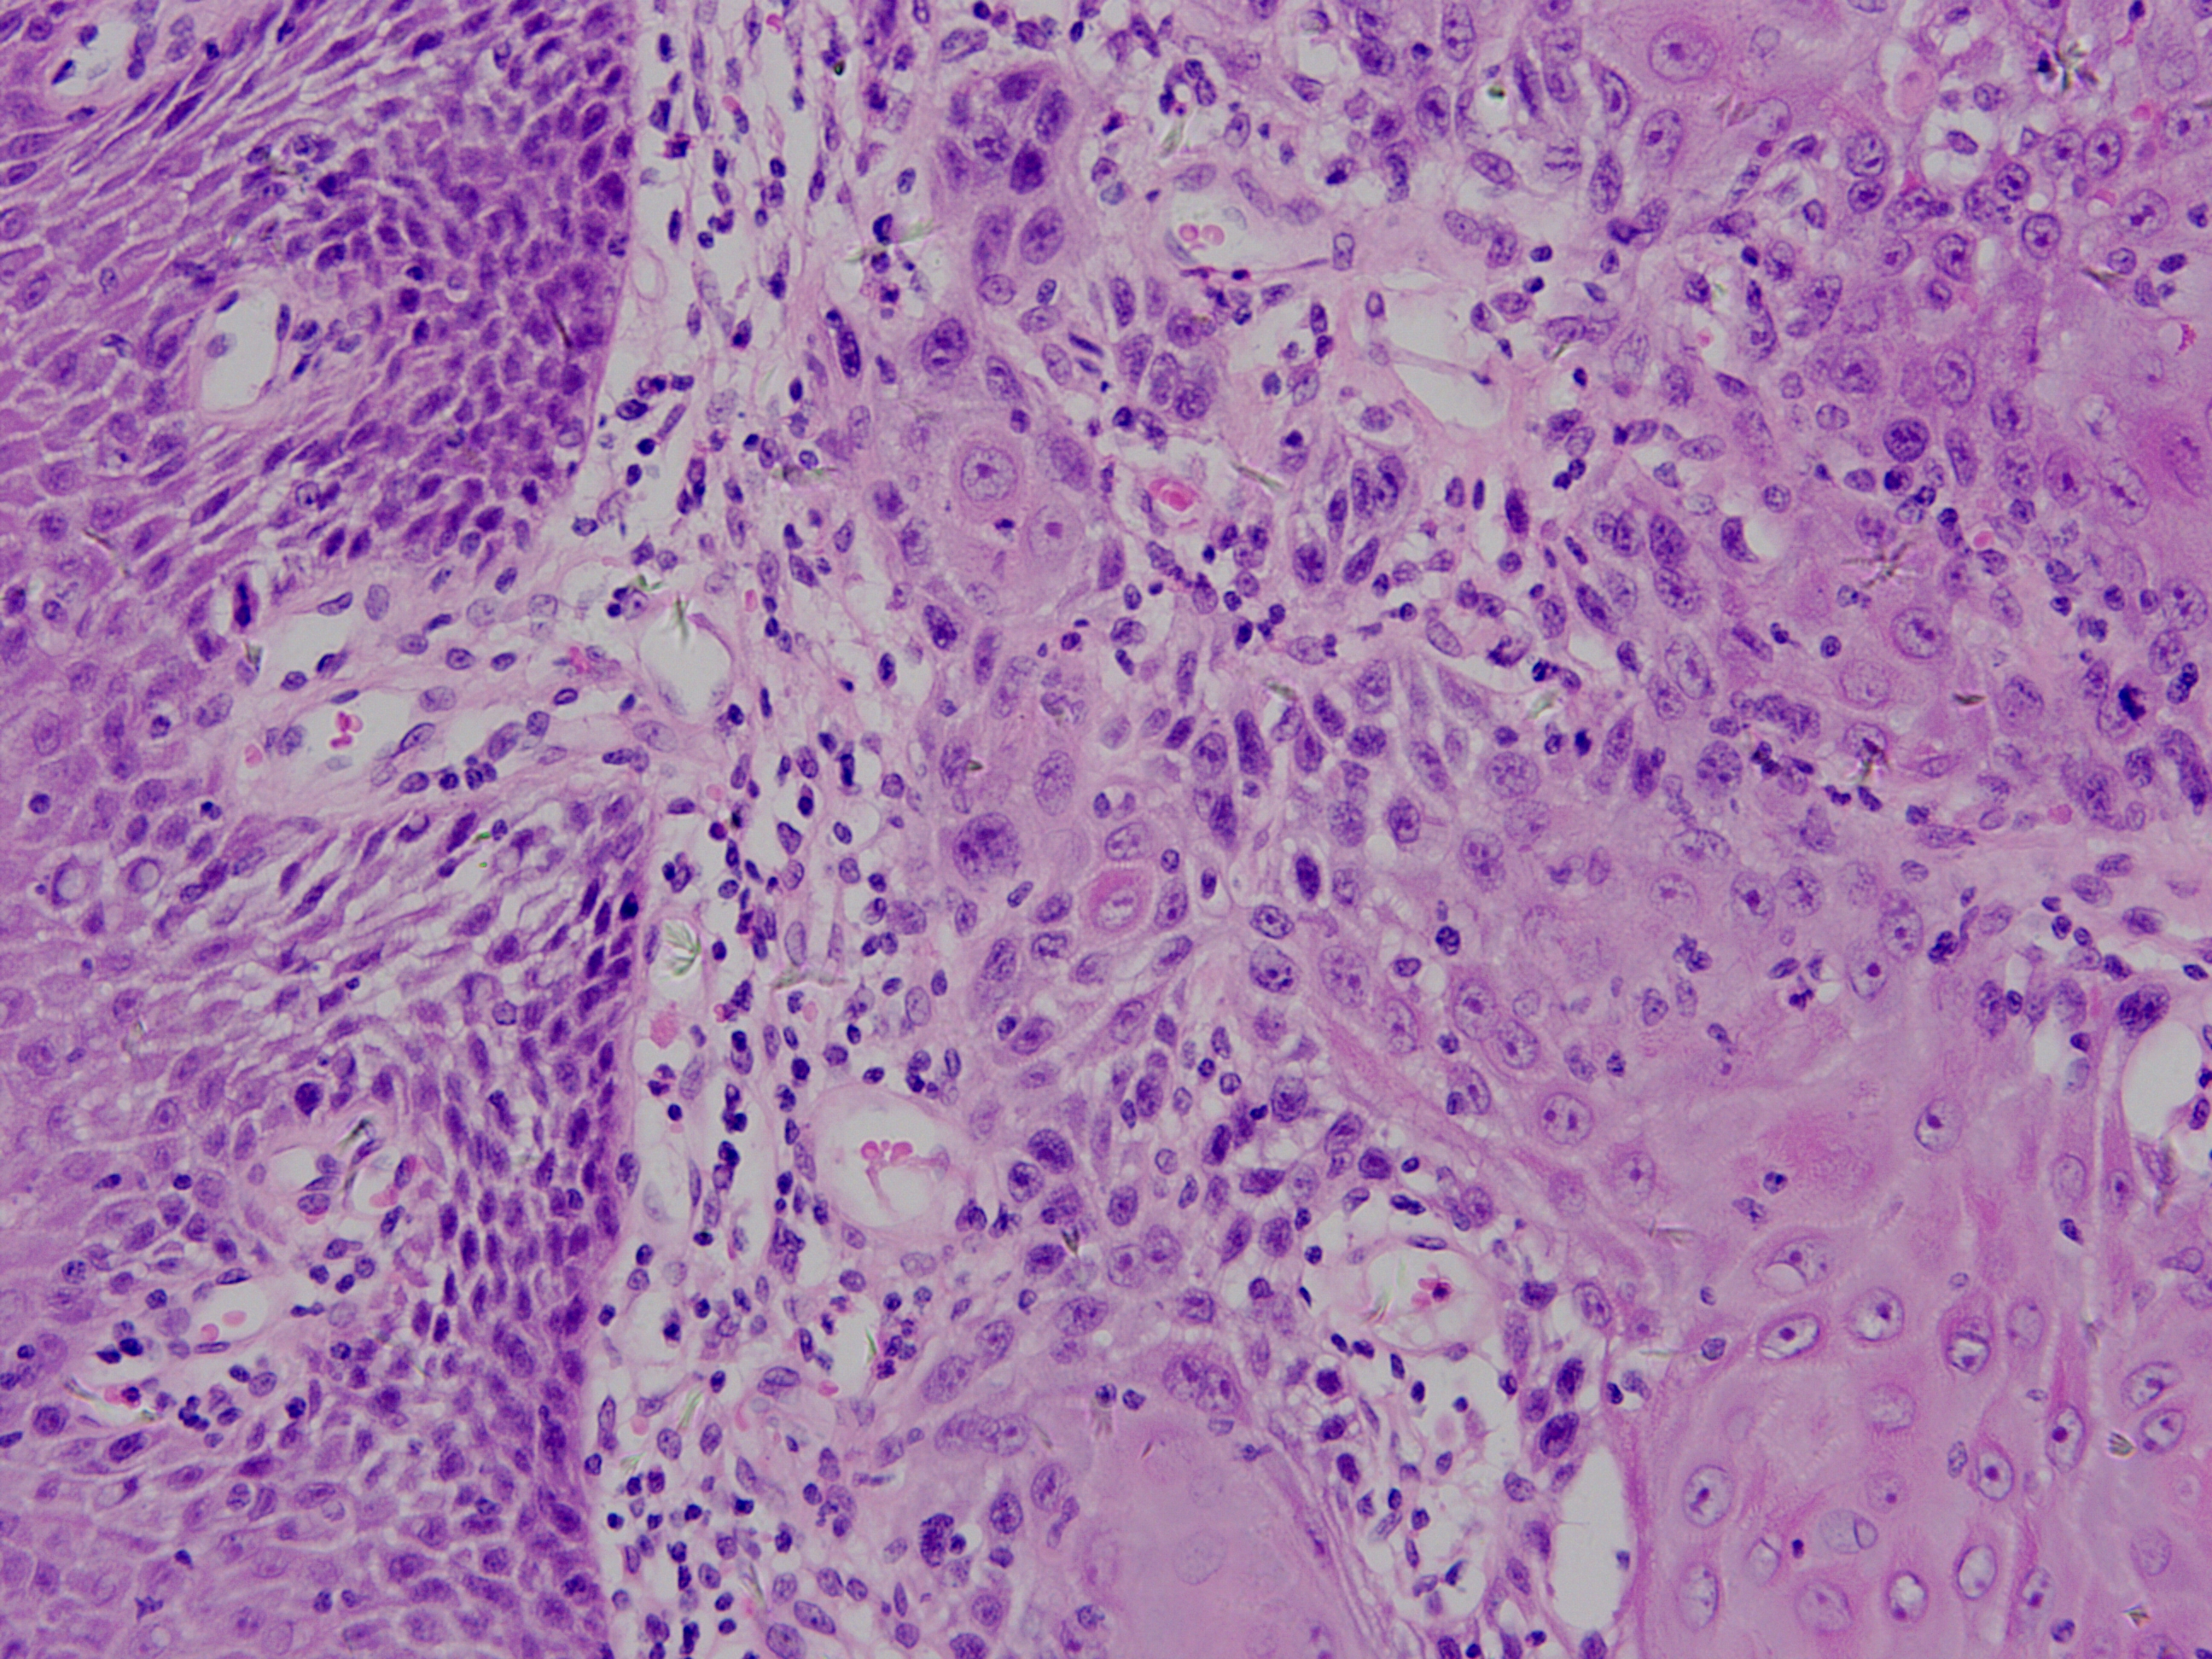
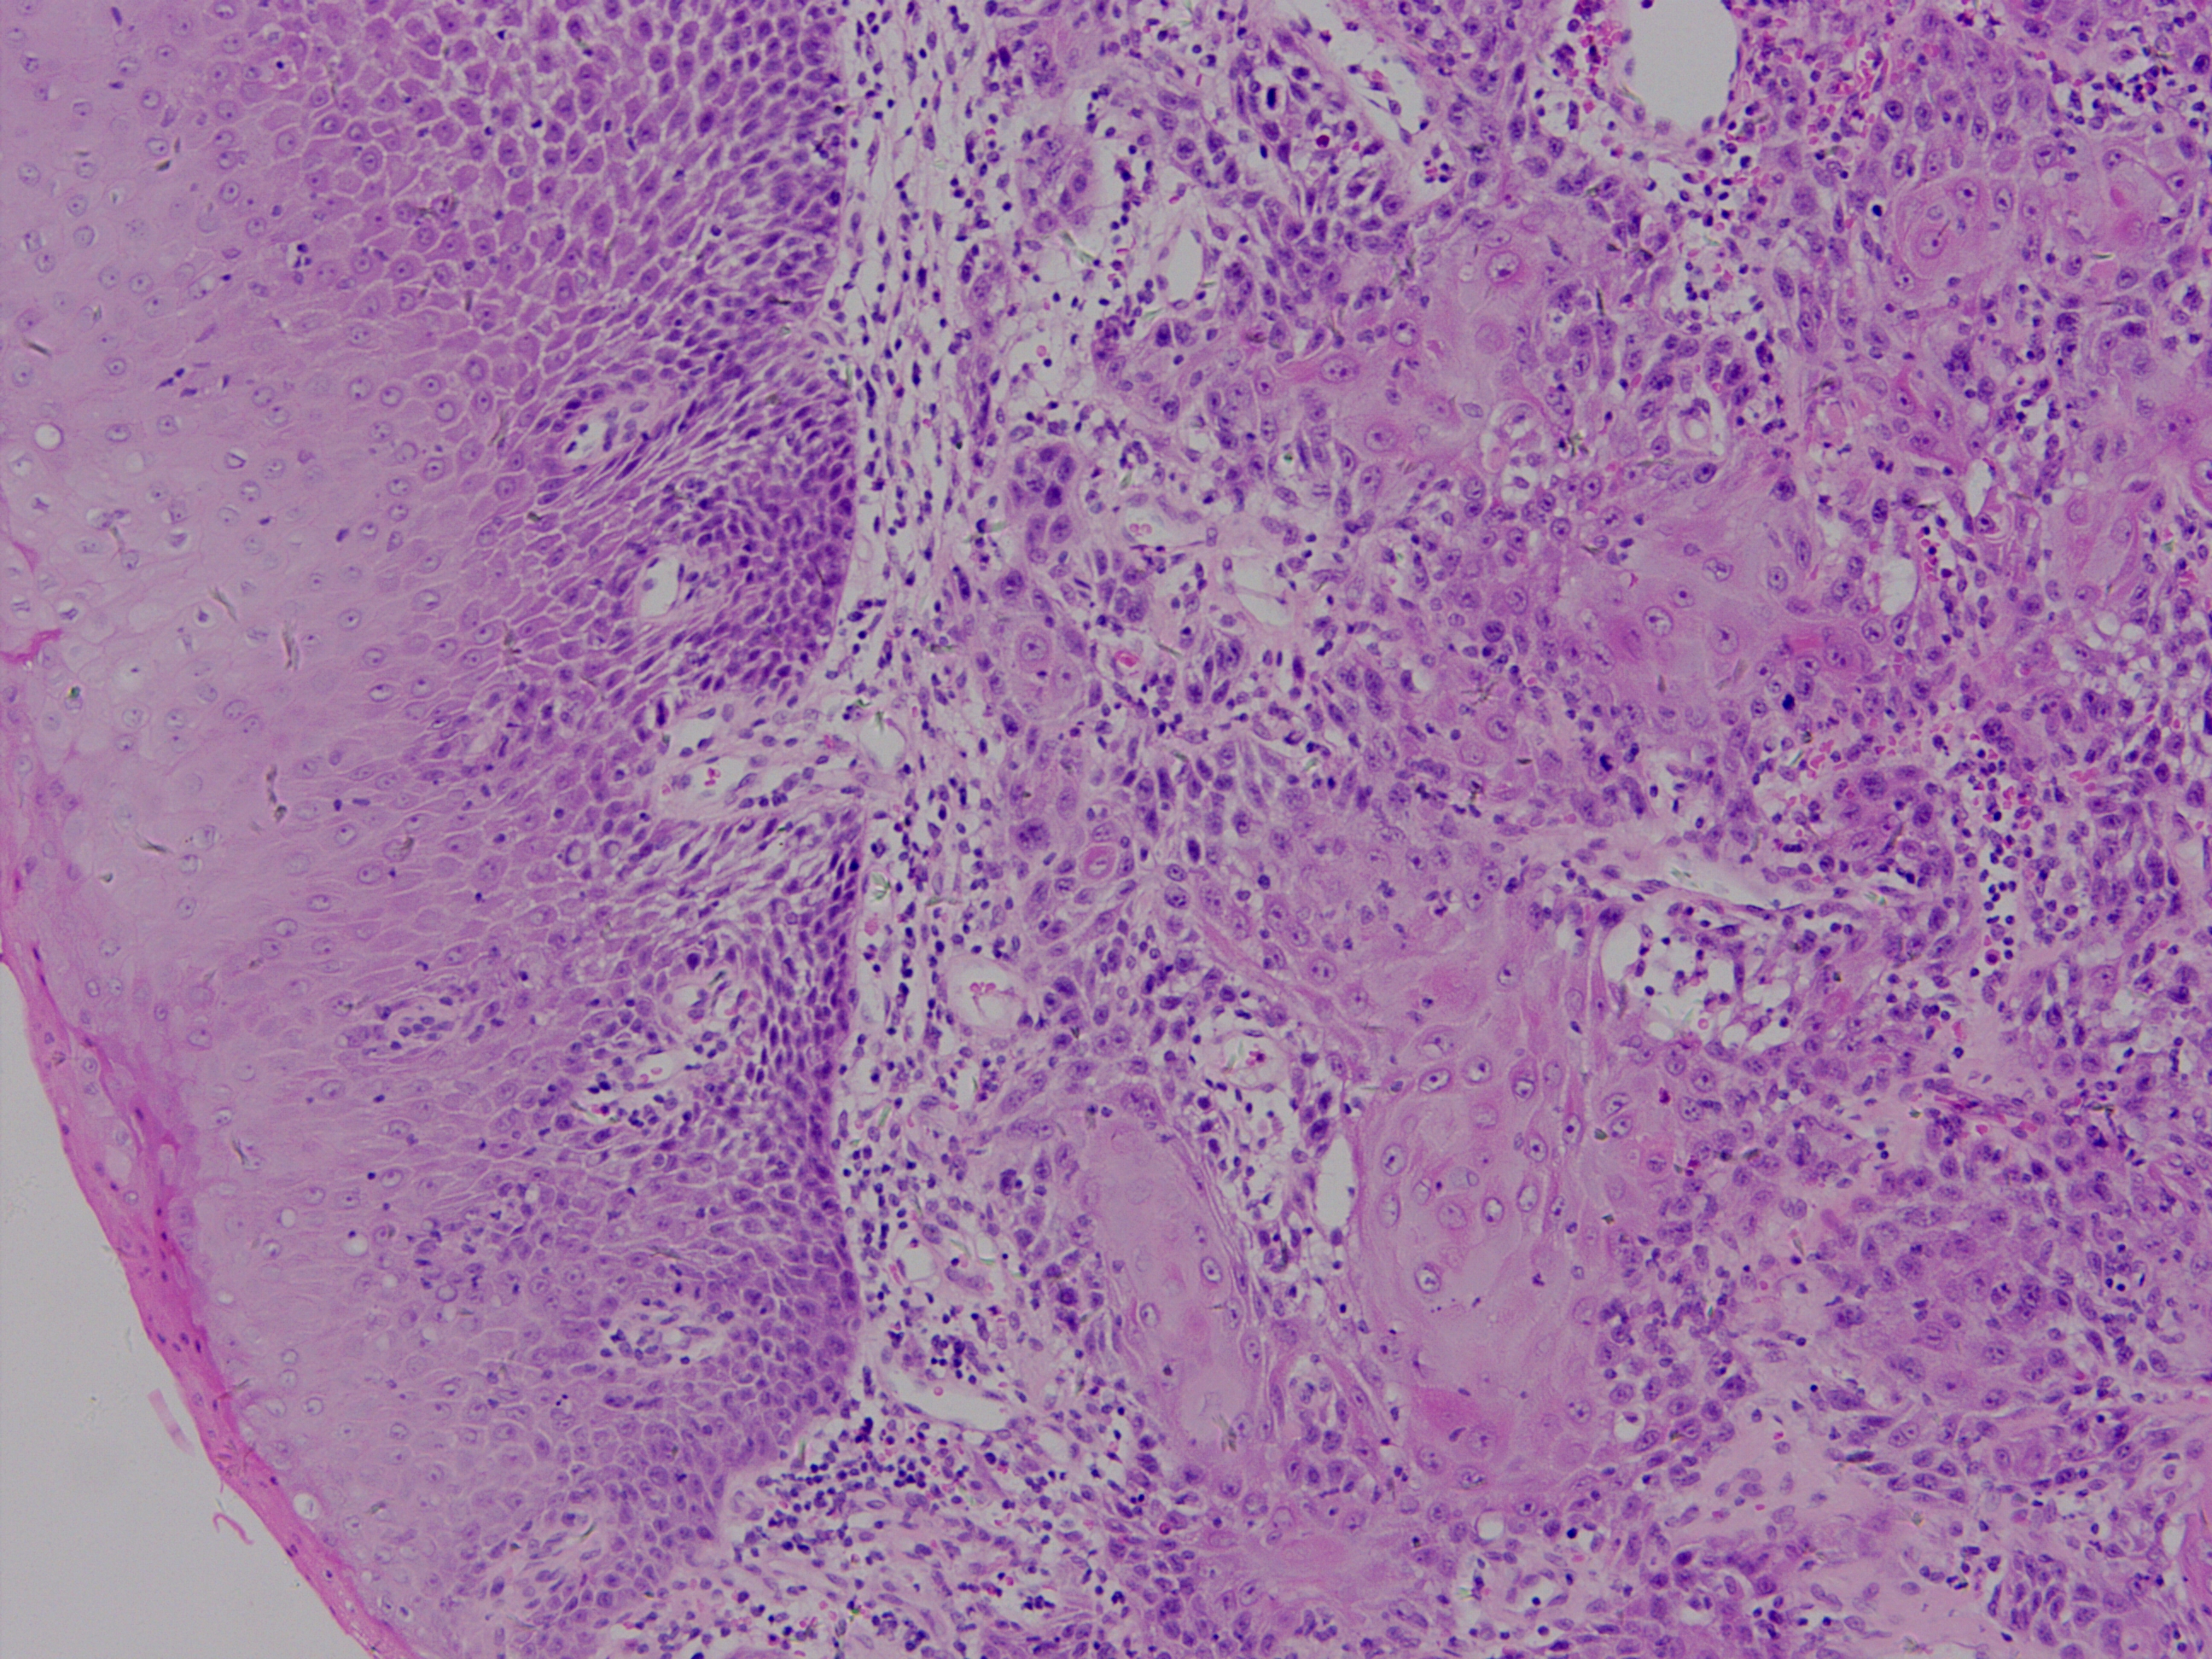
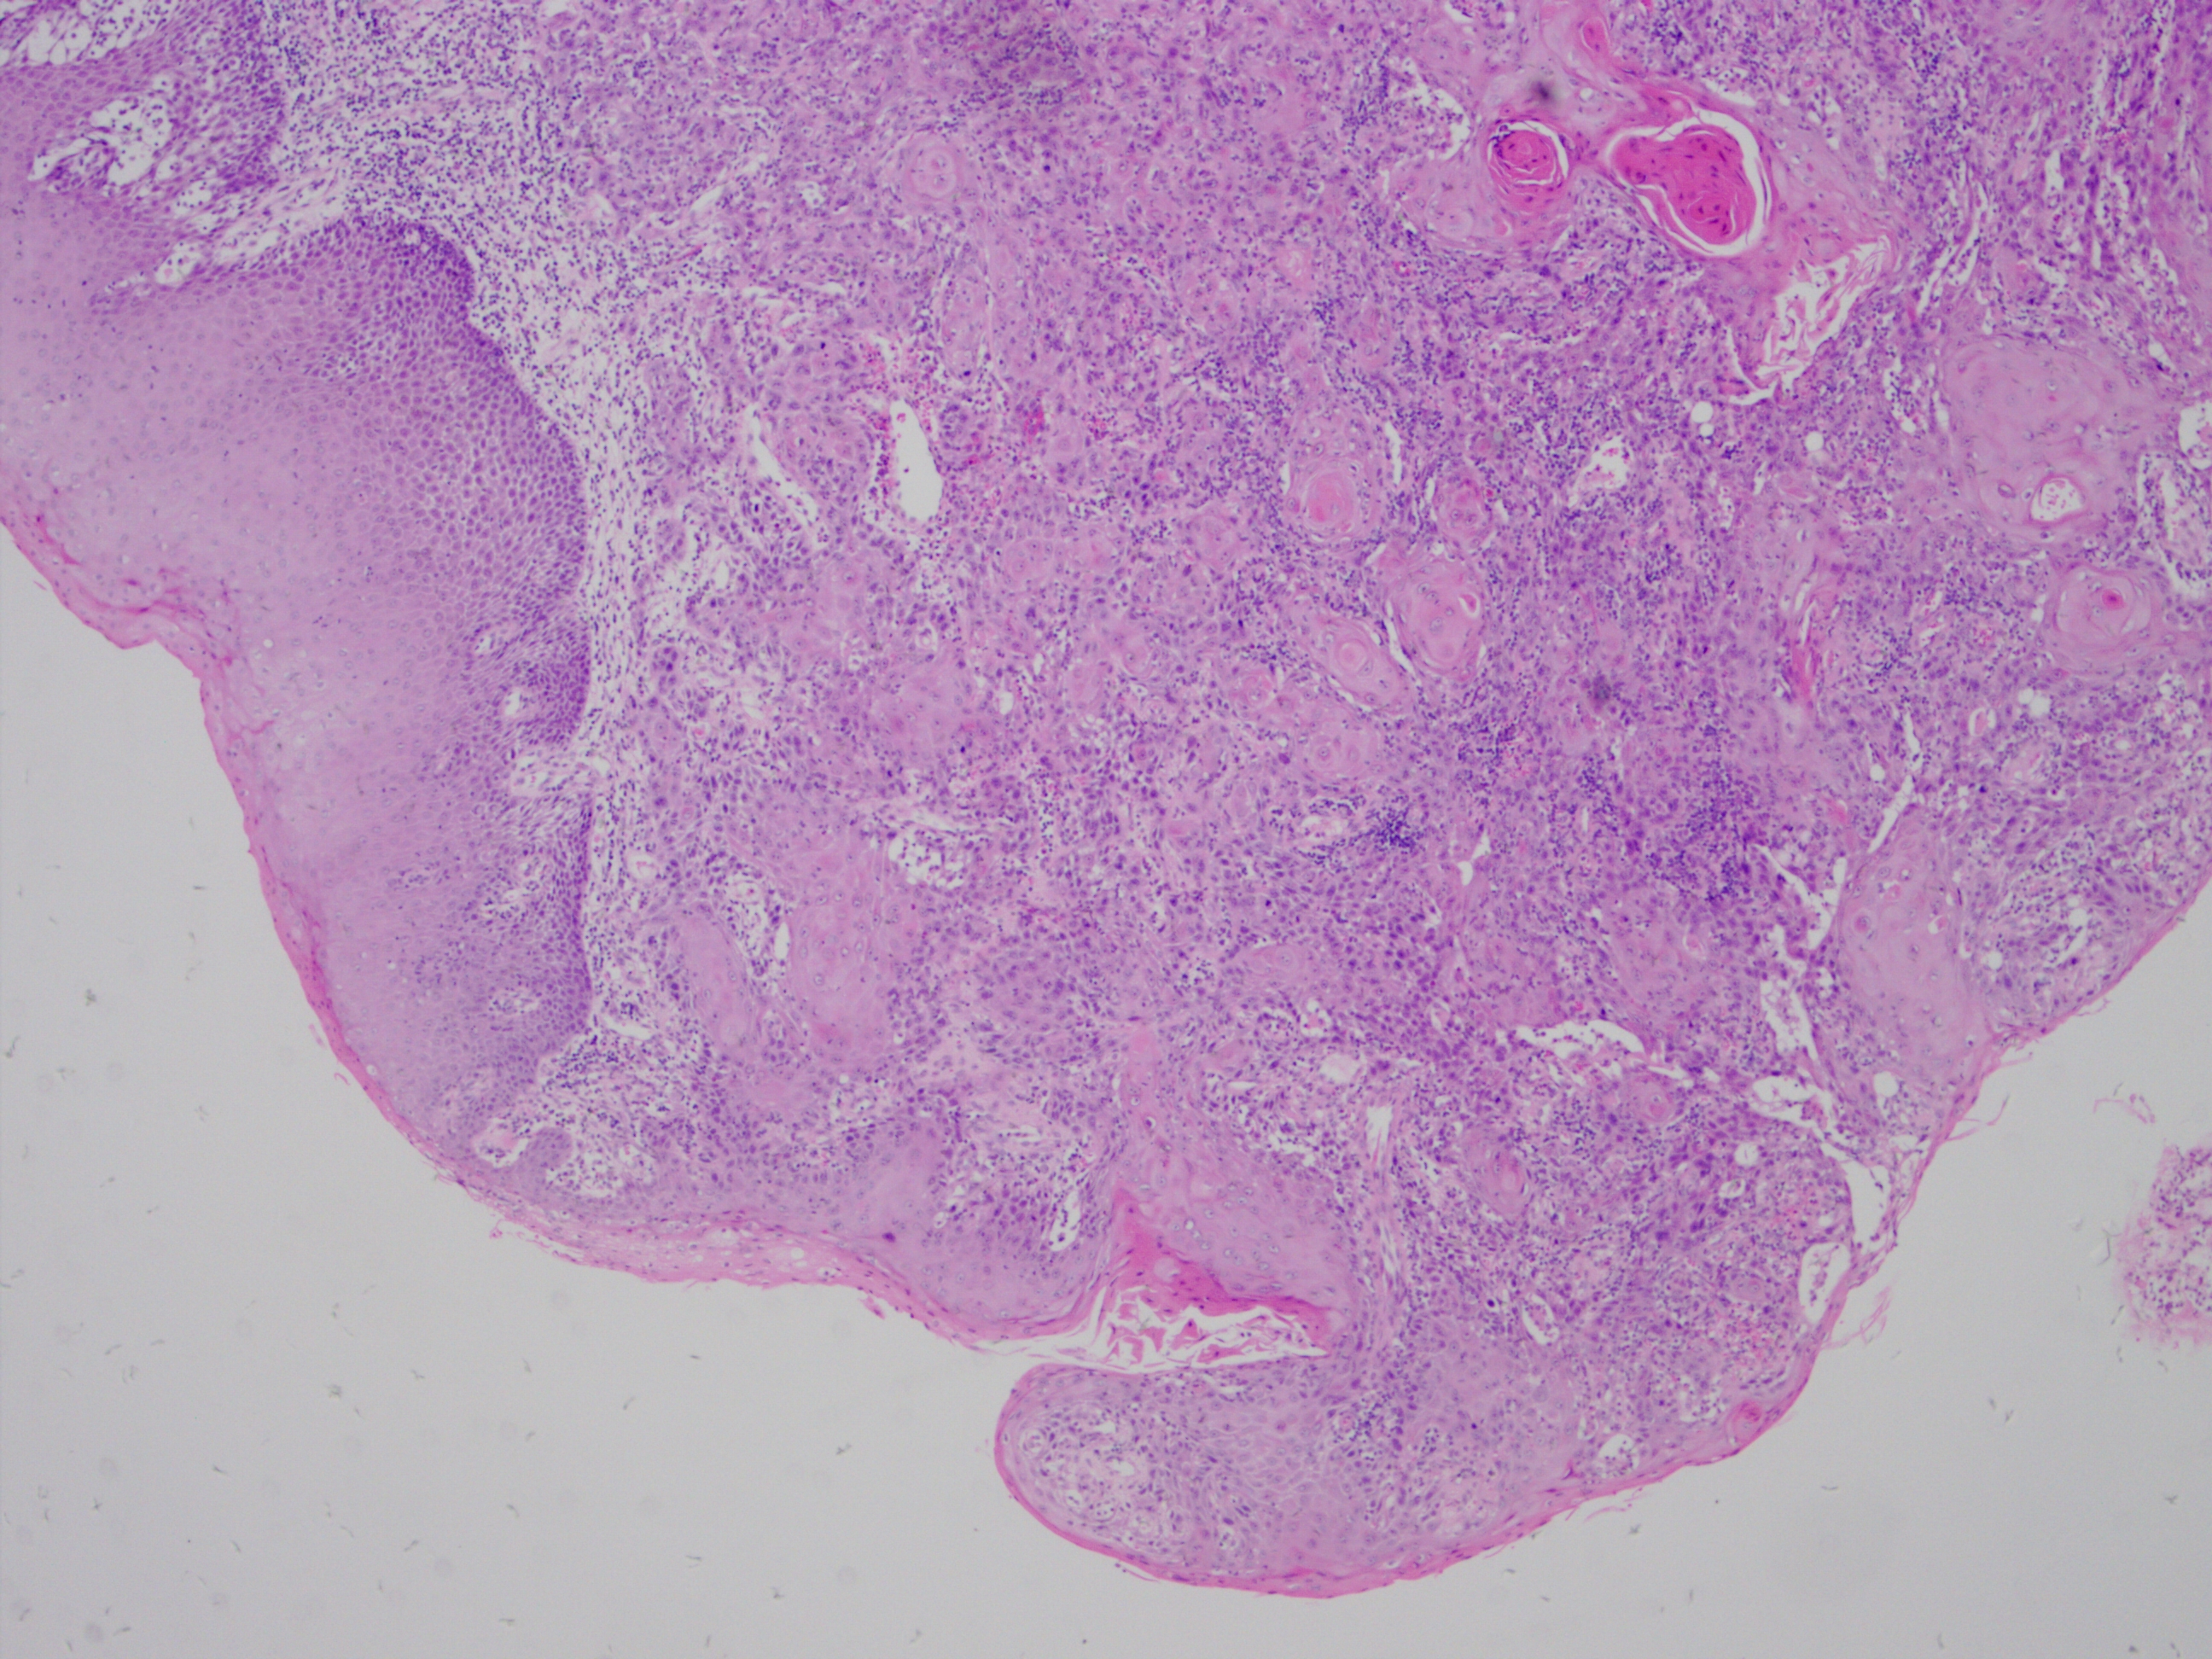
H&E section from the oropharynx or palate showing the tumor at ×200, ×100 and ×40, in that order.
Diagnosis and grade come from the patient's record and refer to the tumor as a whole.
Pathology gave a diagnosis of squamous cell carcinoma (SCC), well differentiated.